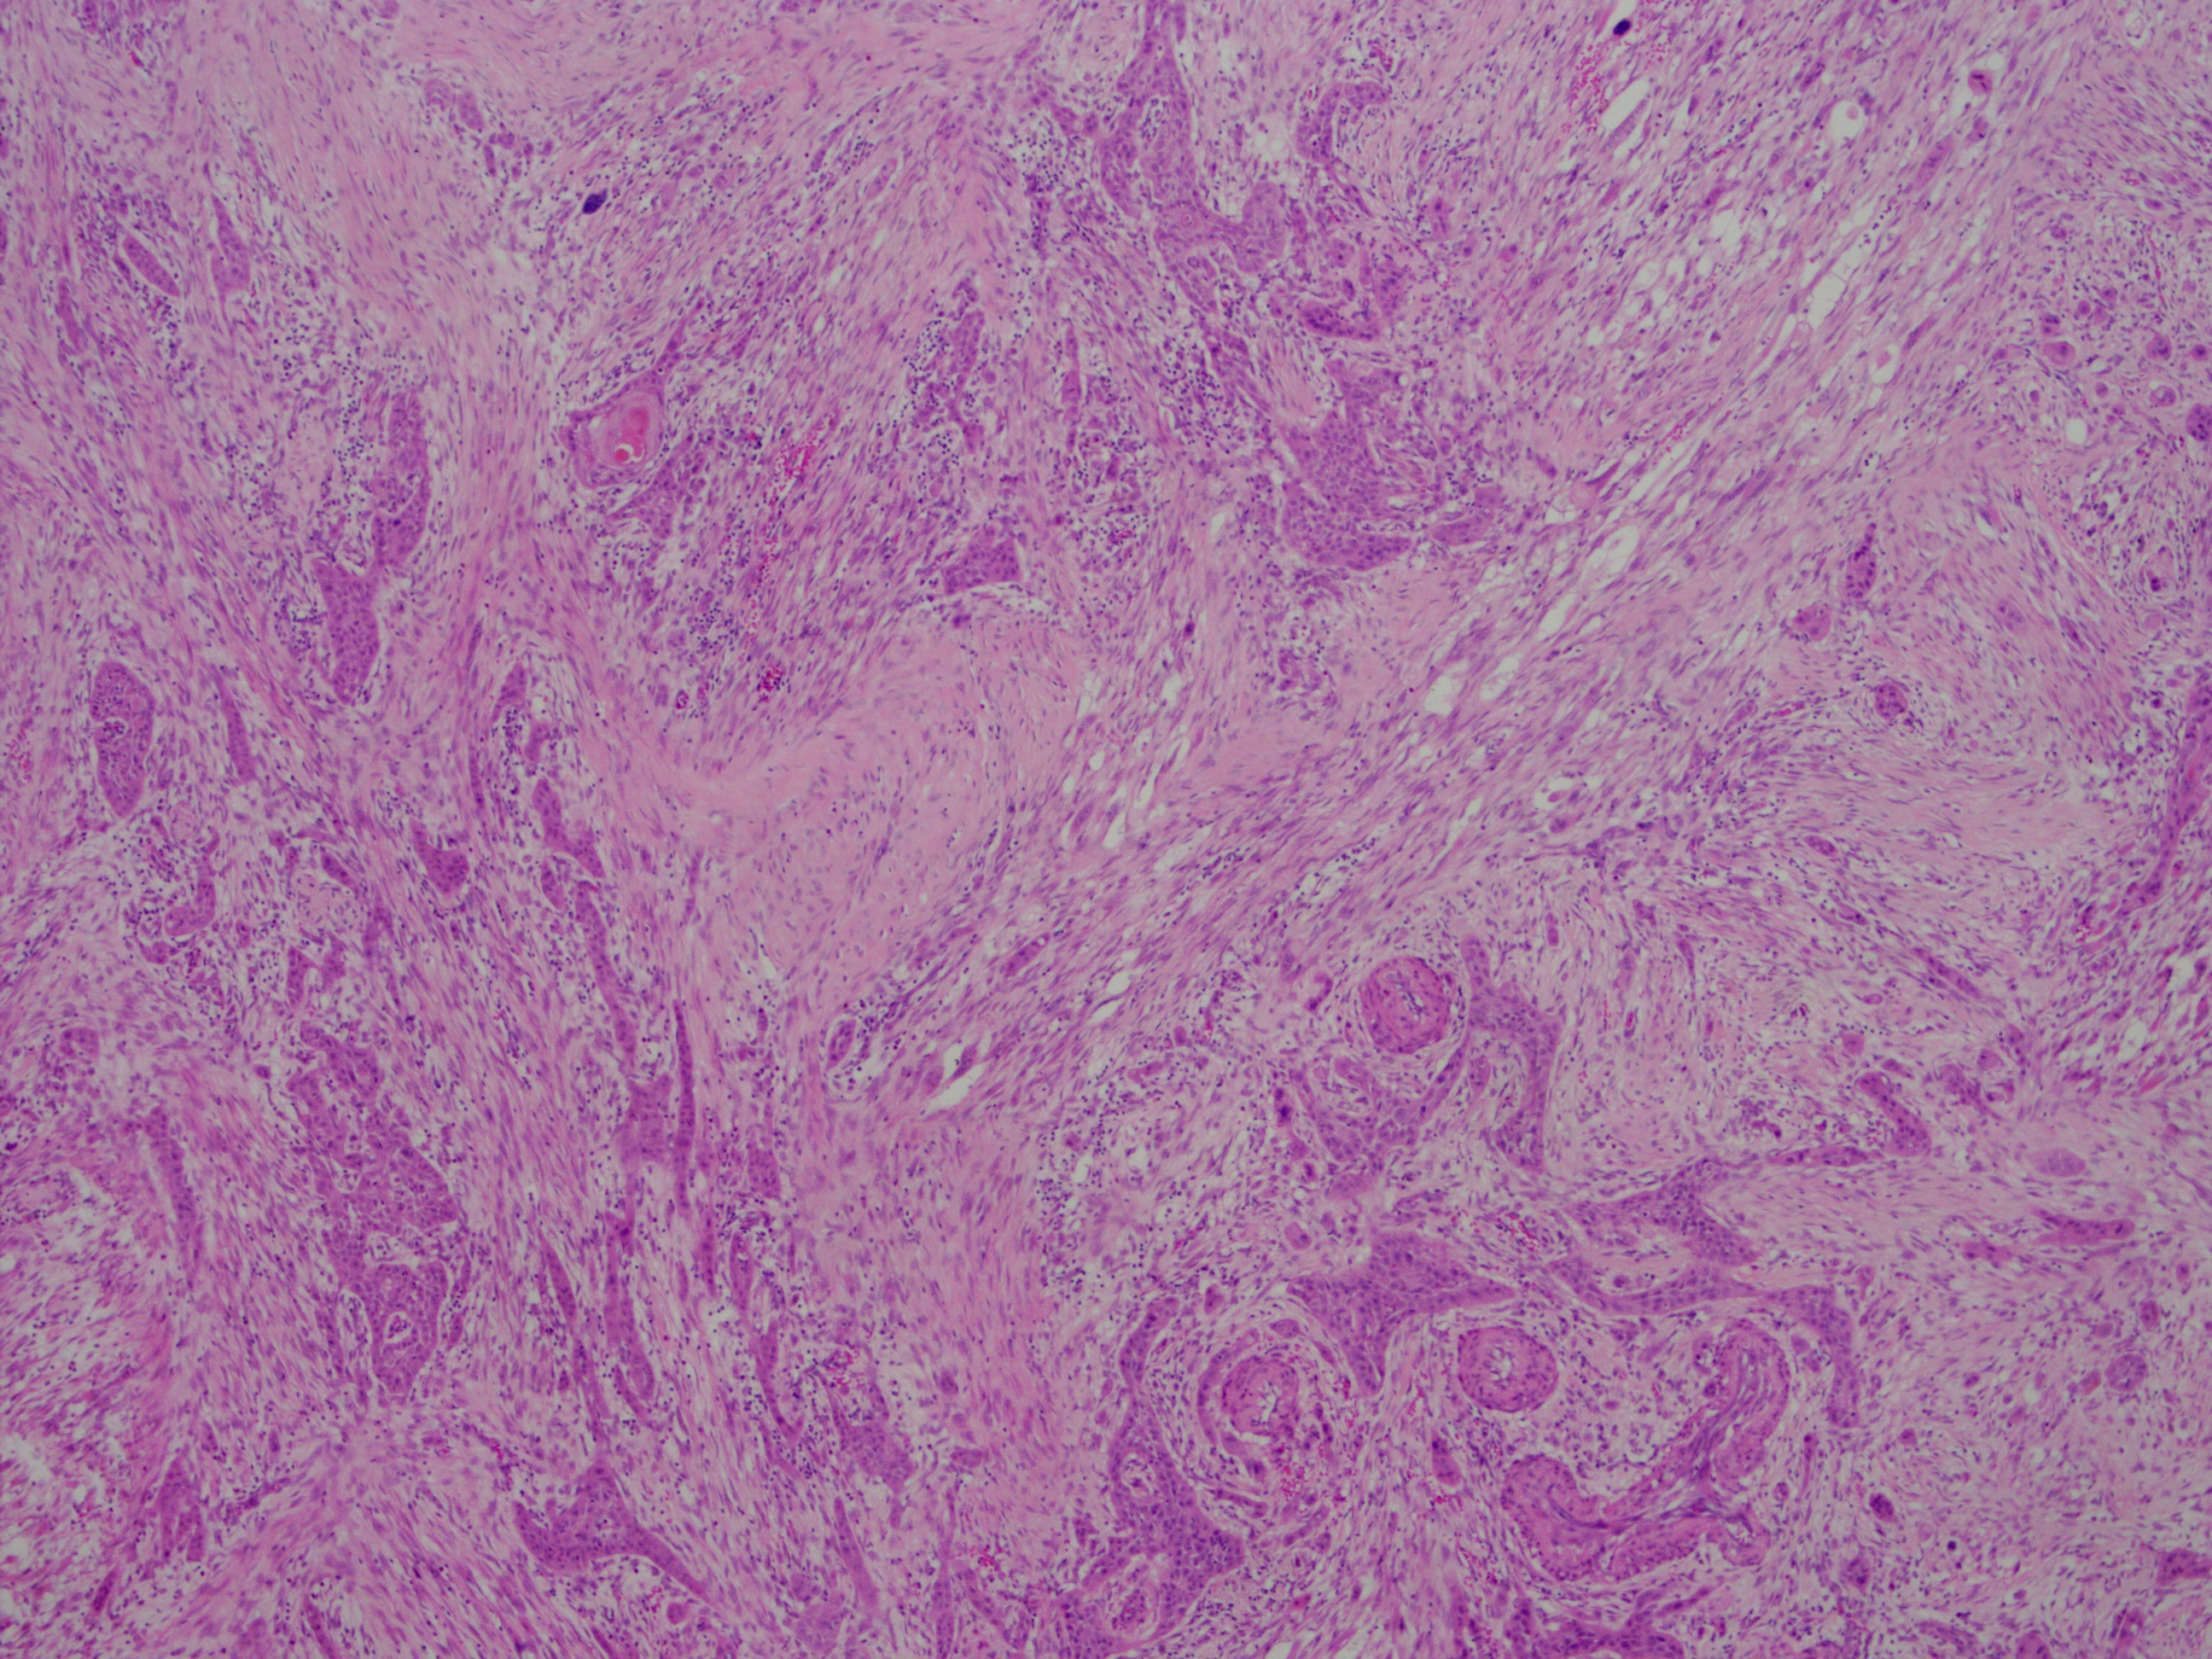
View 1: original magnification ×40.
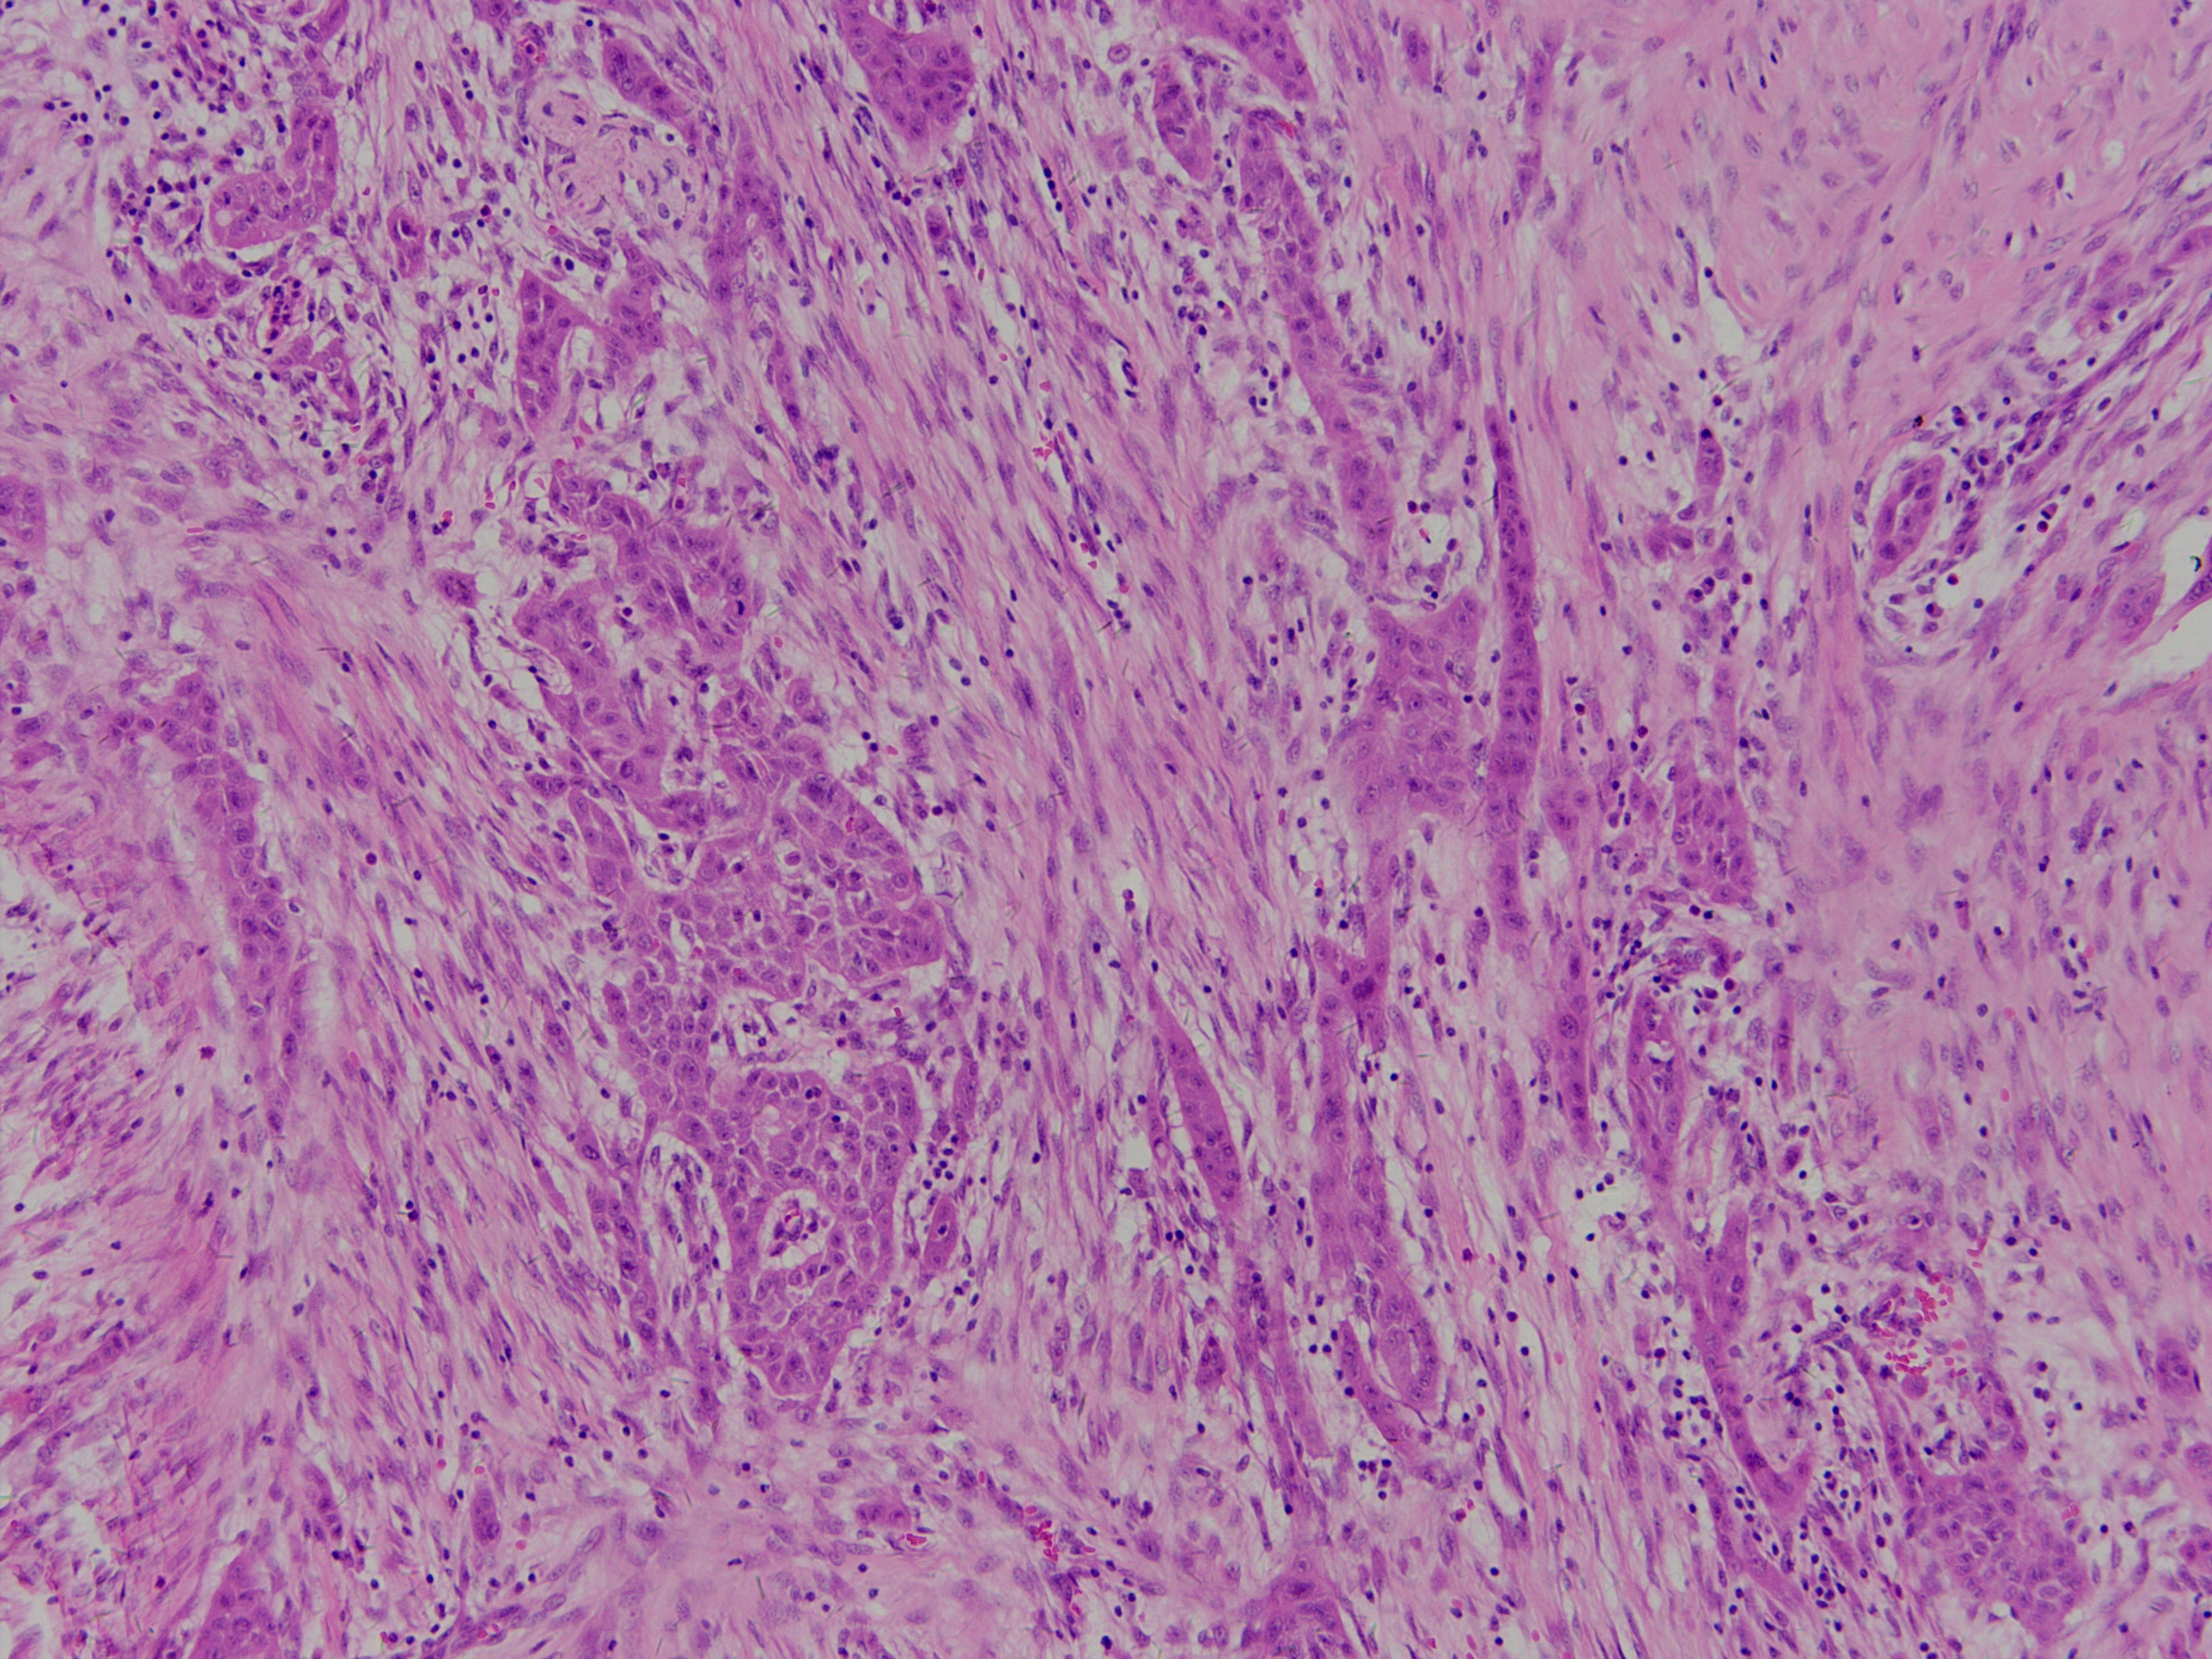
View 2: original magnification ×100.
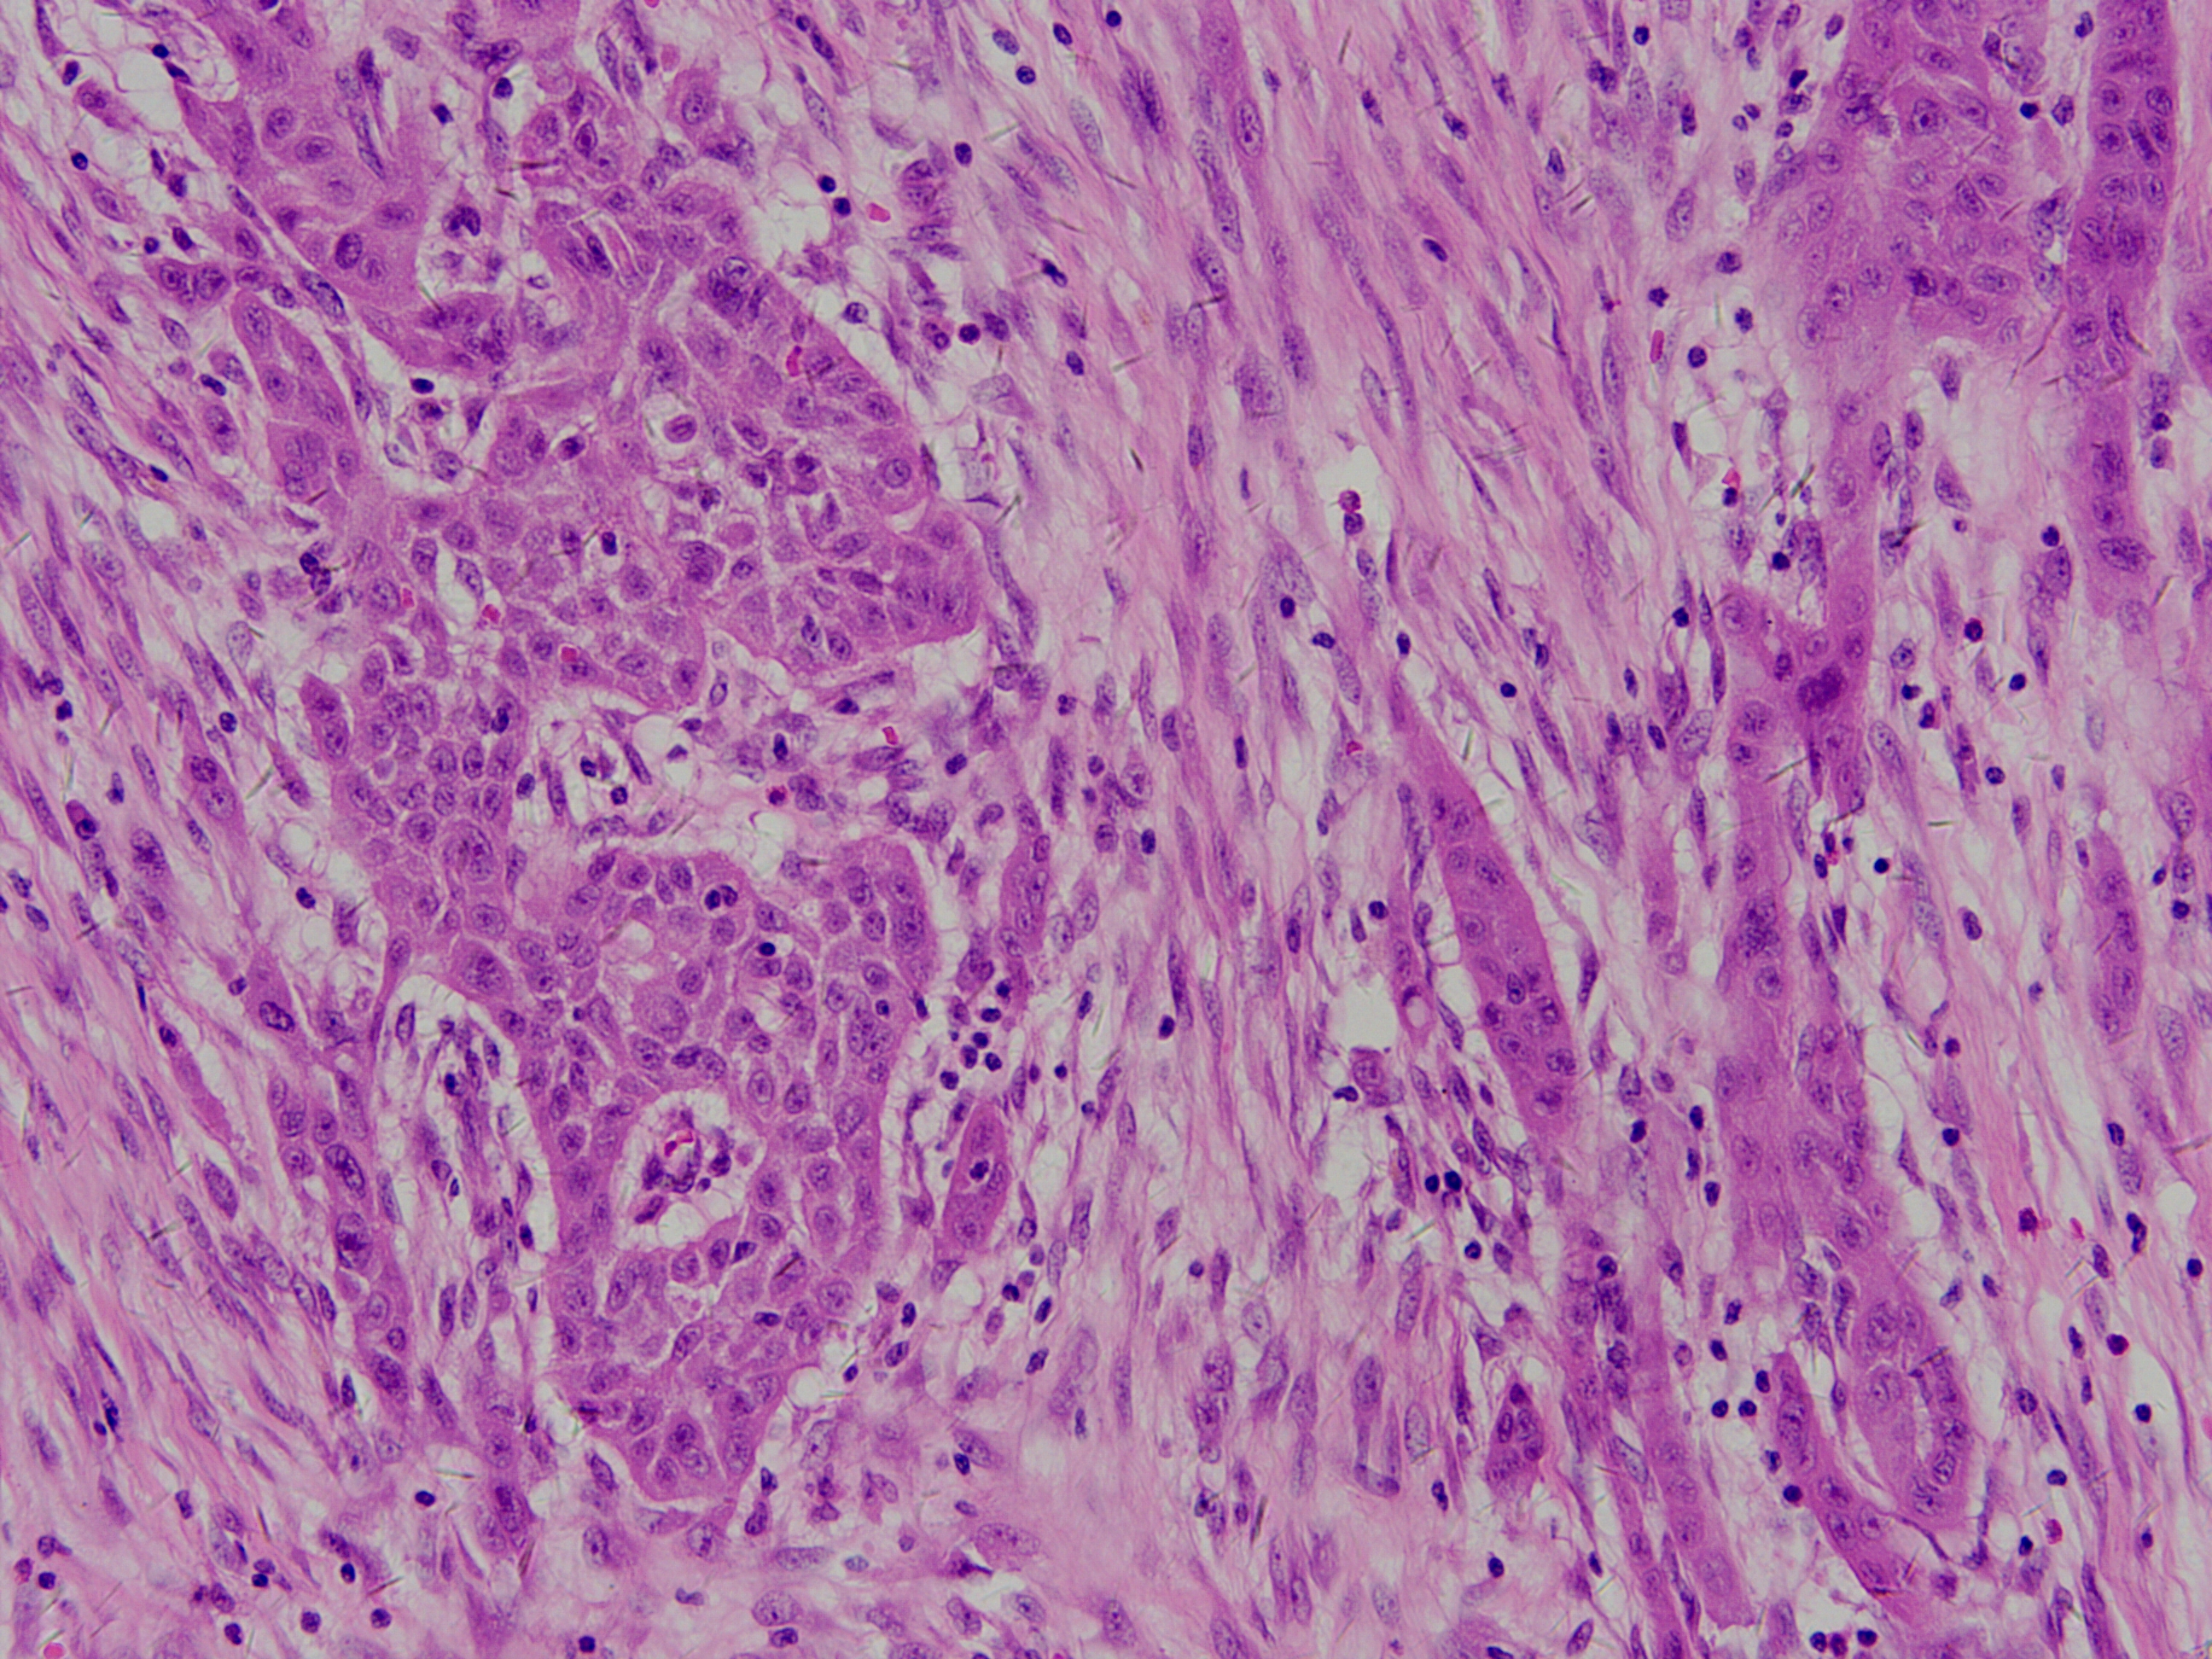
View 3: original magnification ×200.
Histology of a lesion of the tongue (H&E). The pathologist photographed the tumor core.
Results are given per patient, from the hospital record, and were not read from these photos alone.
The patient's tumor was reported as poorly differentiated oral squamous cell carcinoma. The record notes perineural invasion (PNI), vascular invasion and regional lymph node metastasis. The record gives the surgical margin as clear of tumor.